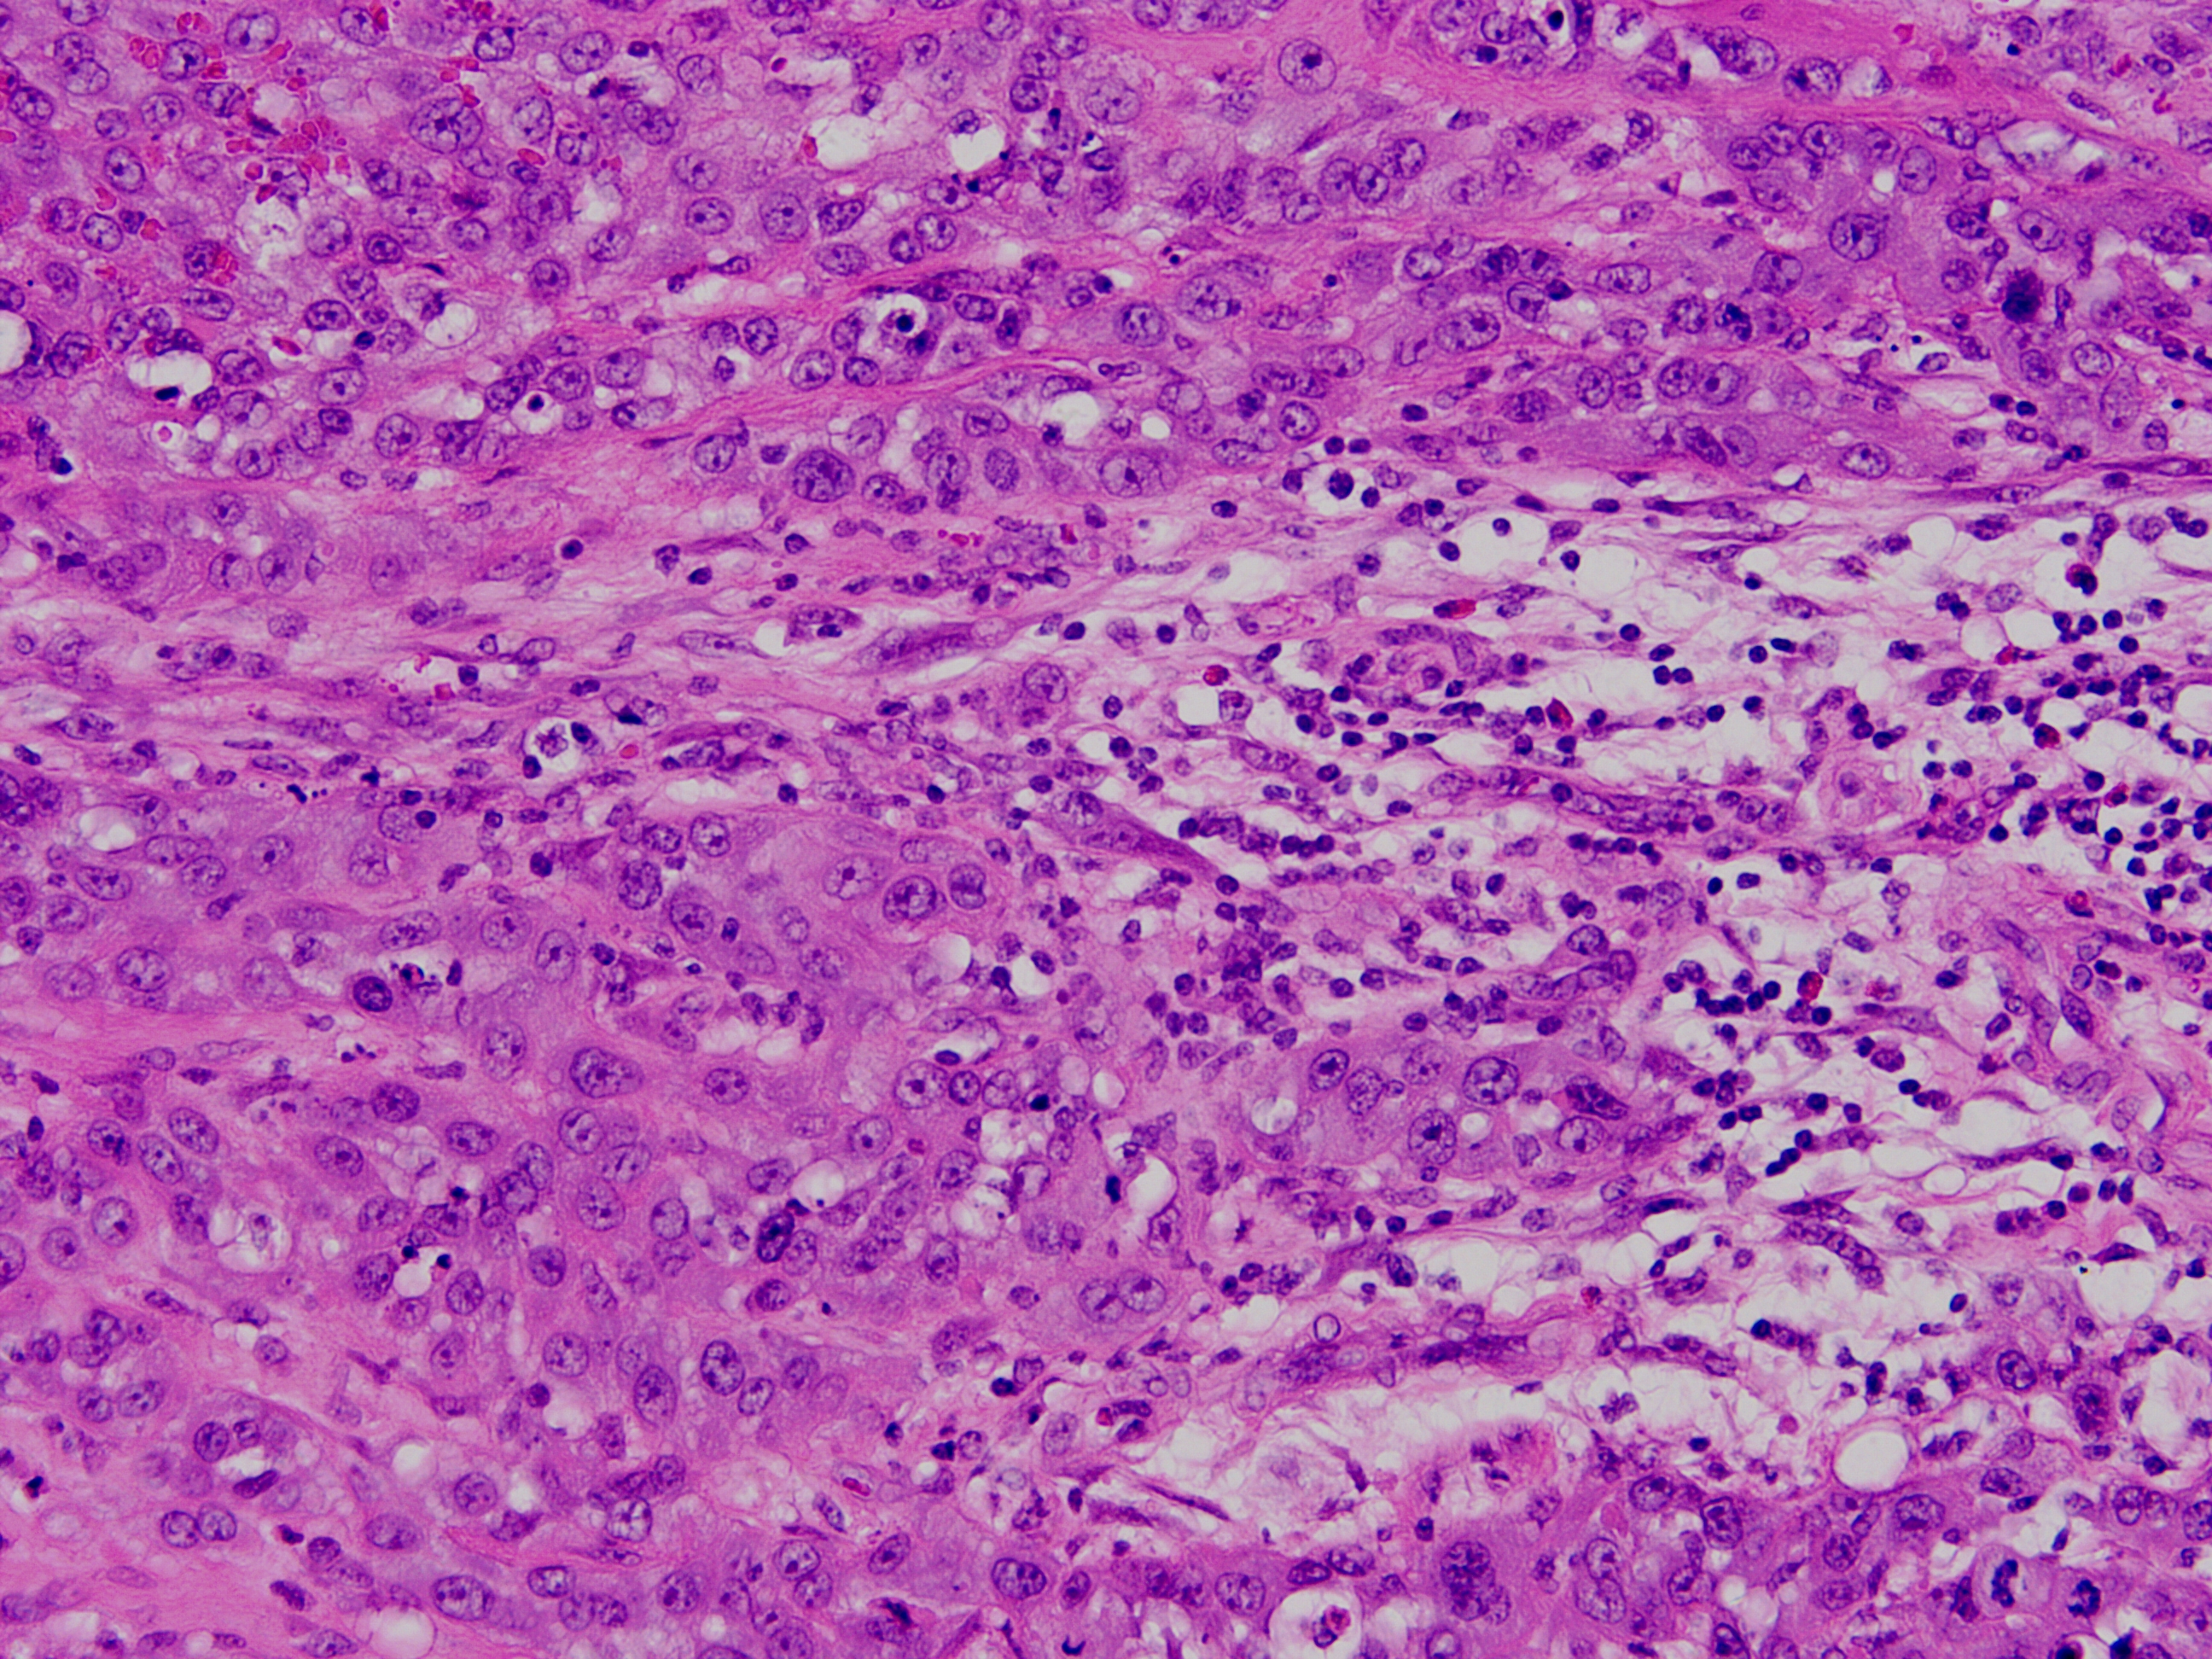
(H&E, total magnification 200×)
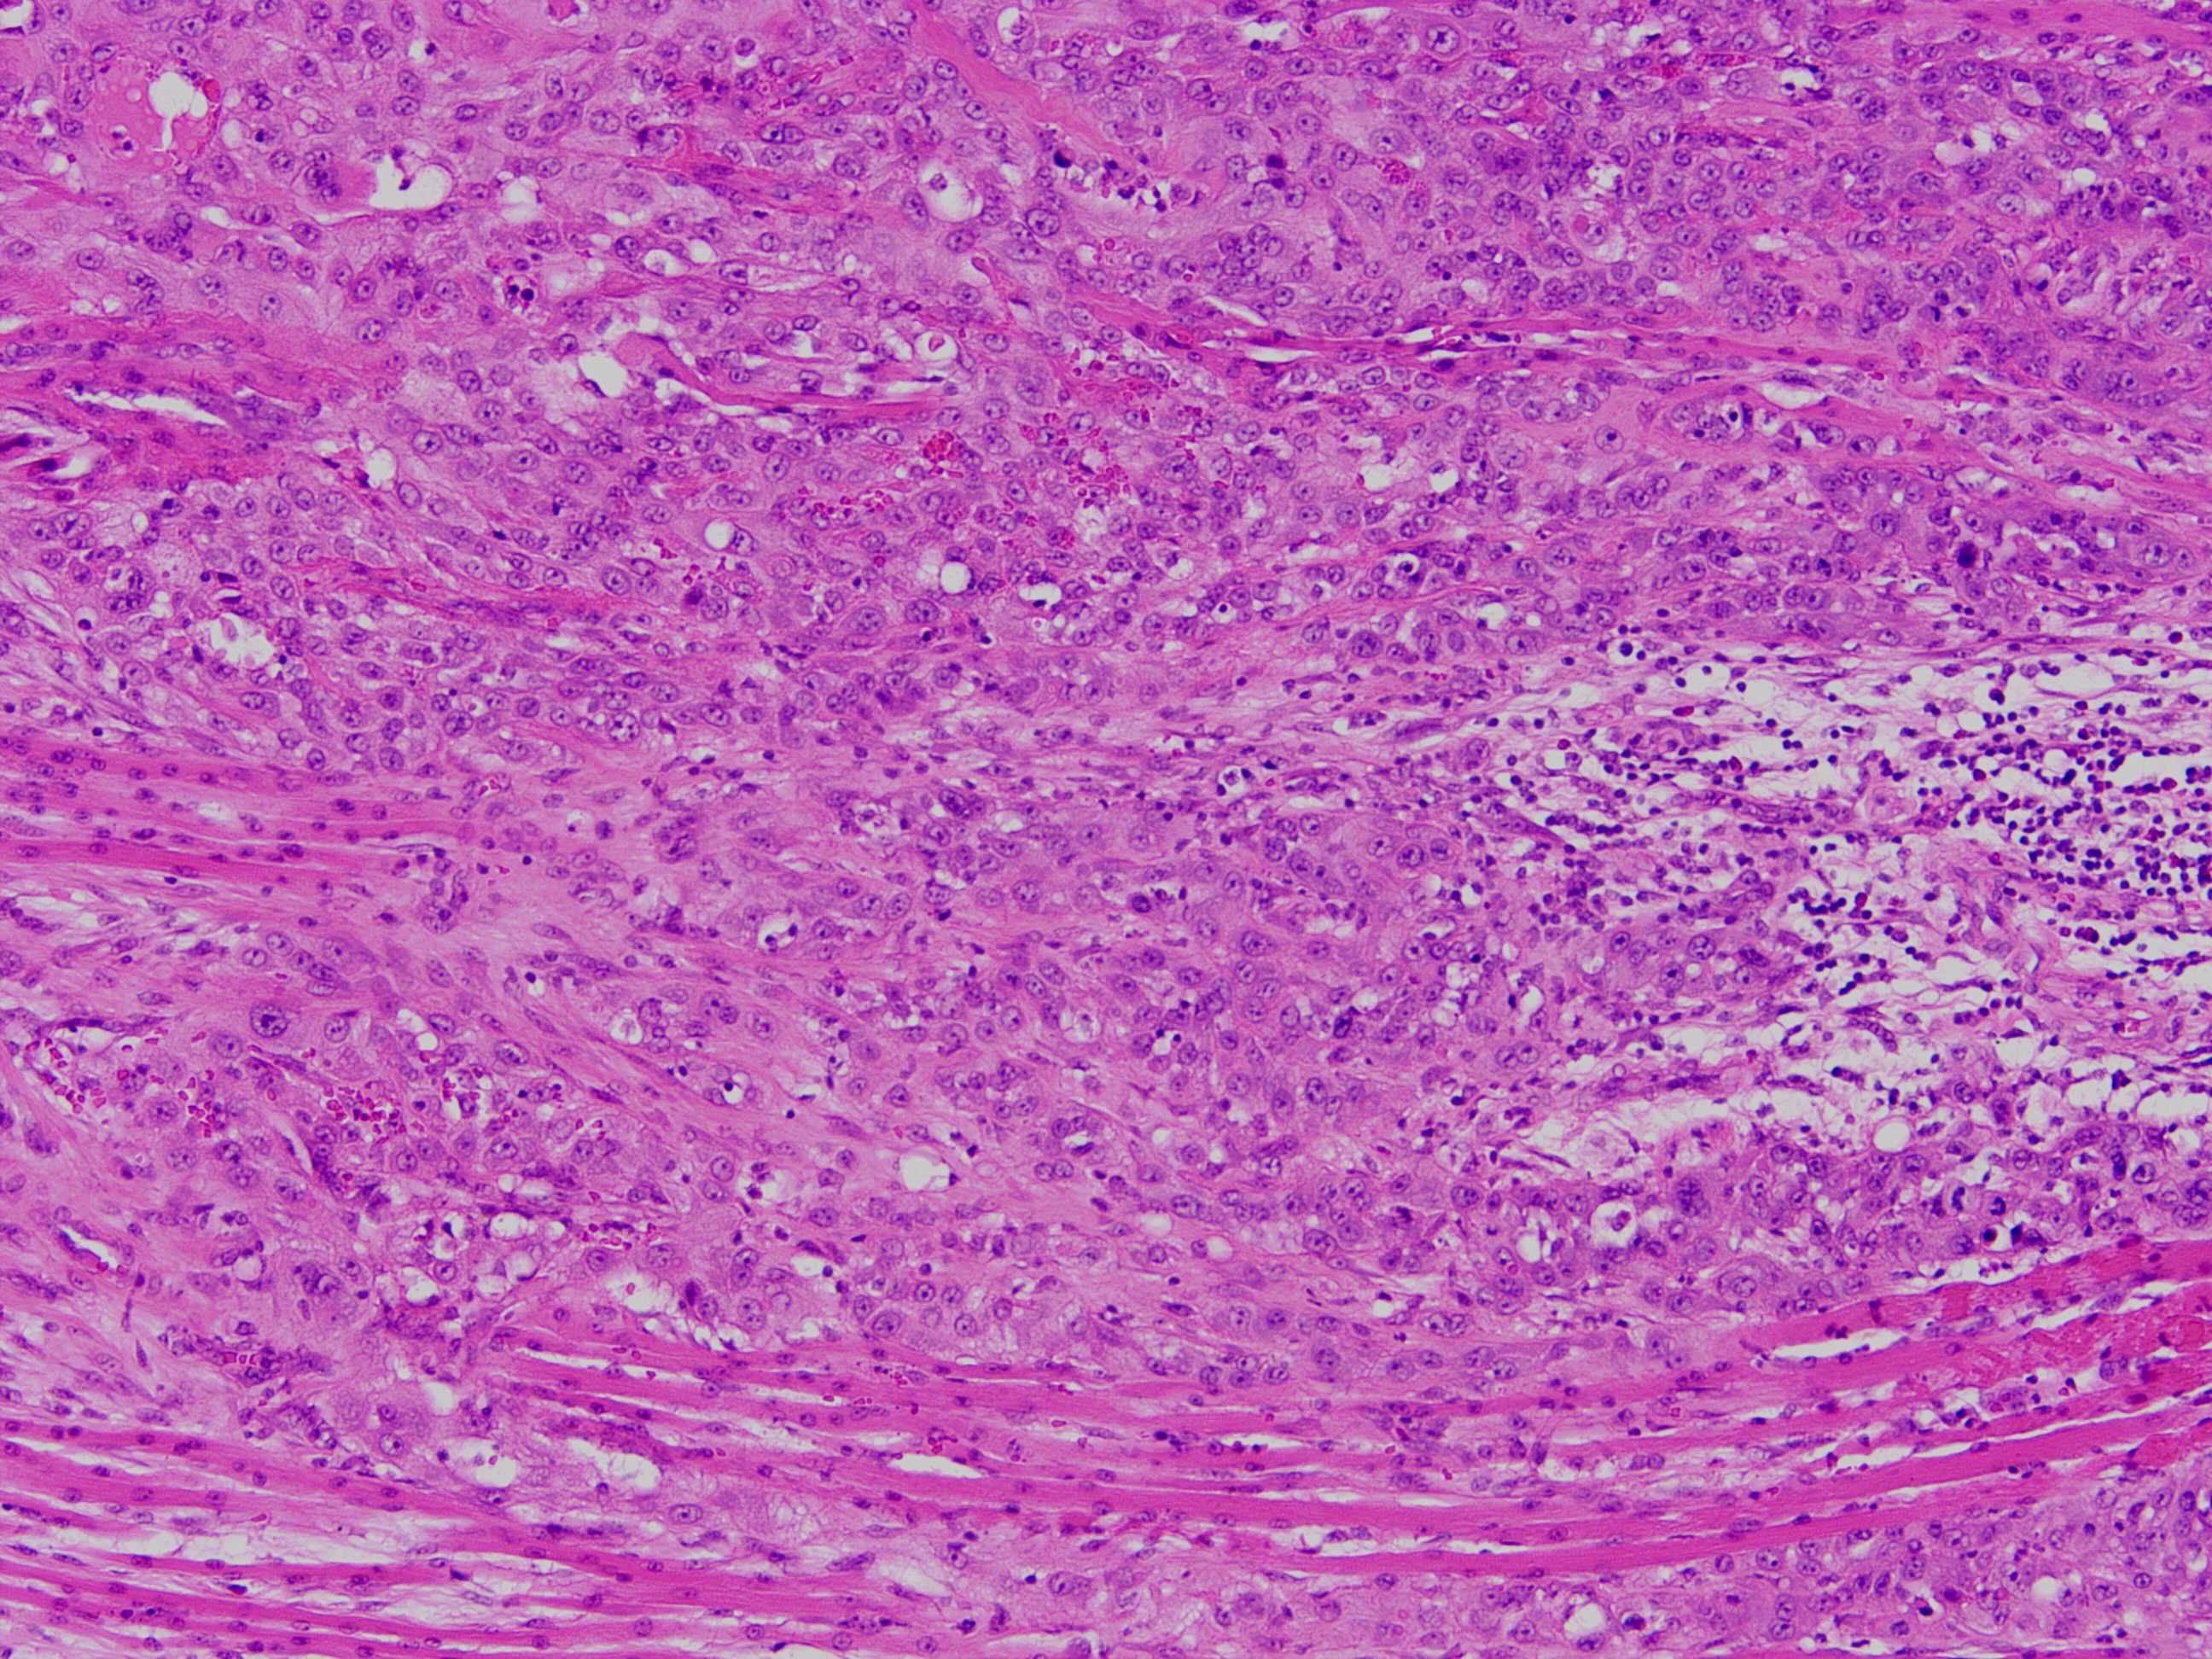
(H&E, total magnification 100×)
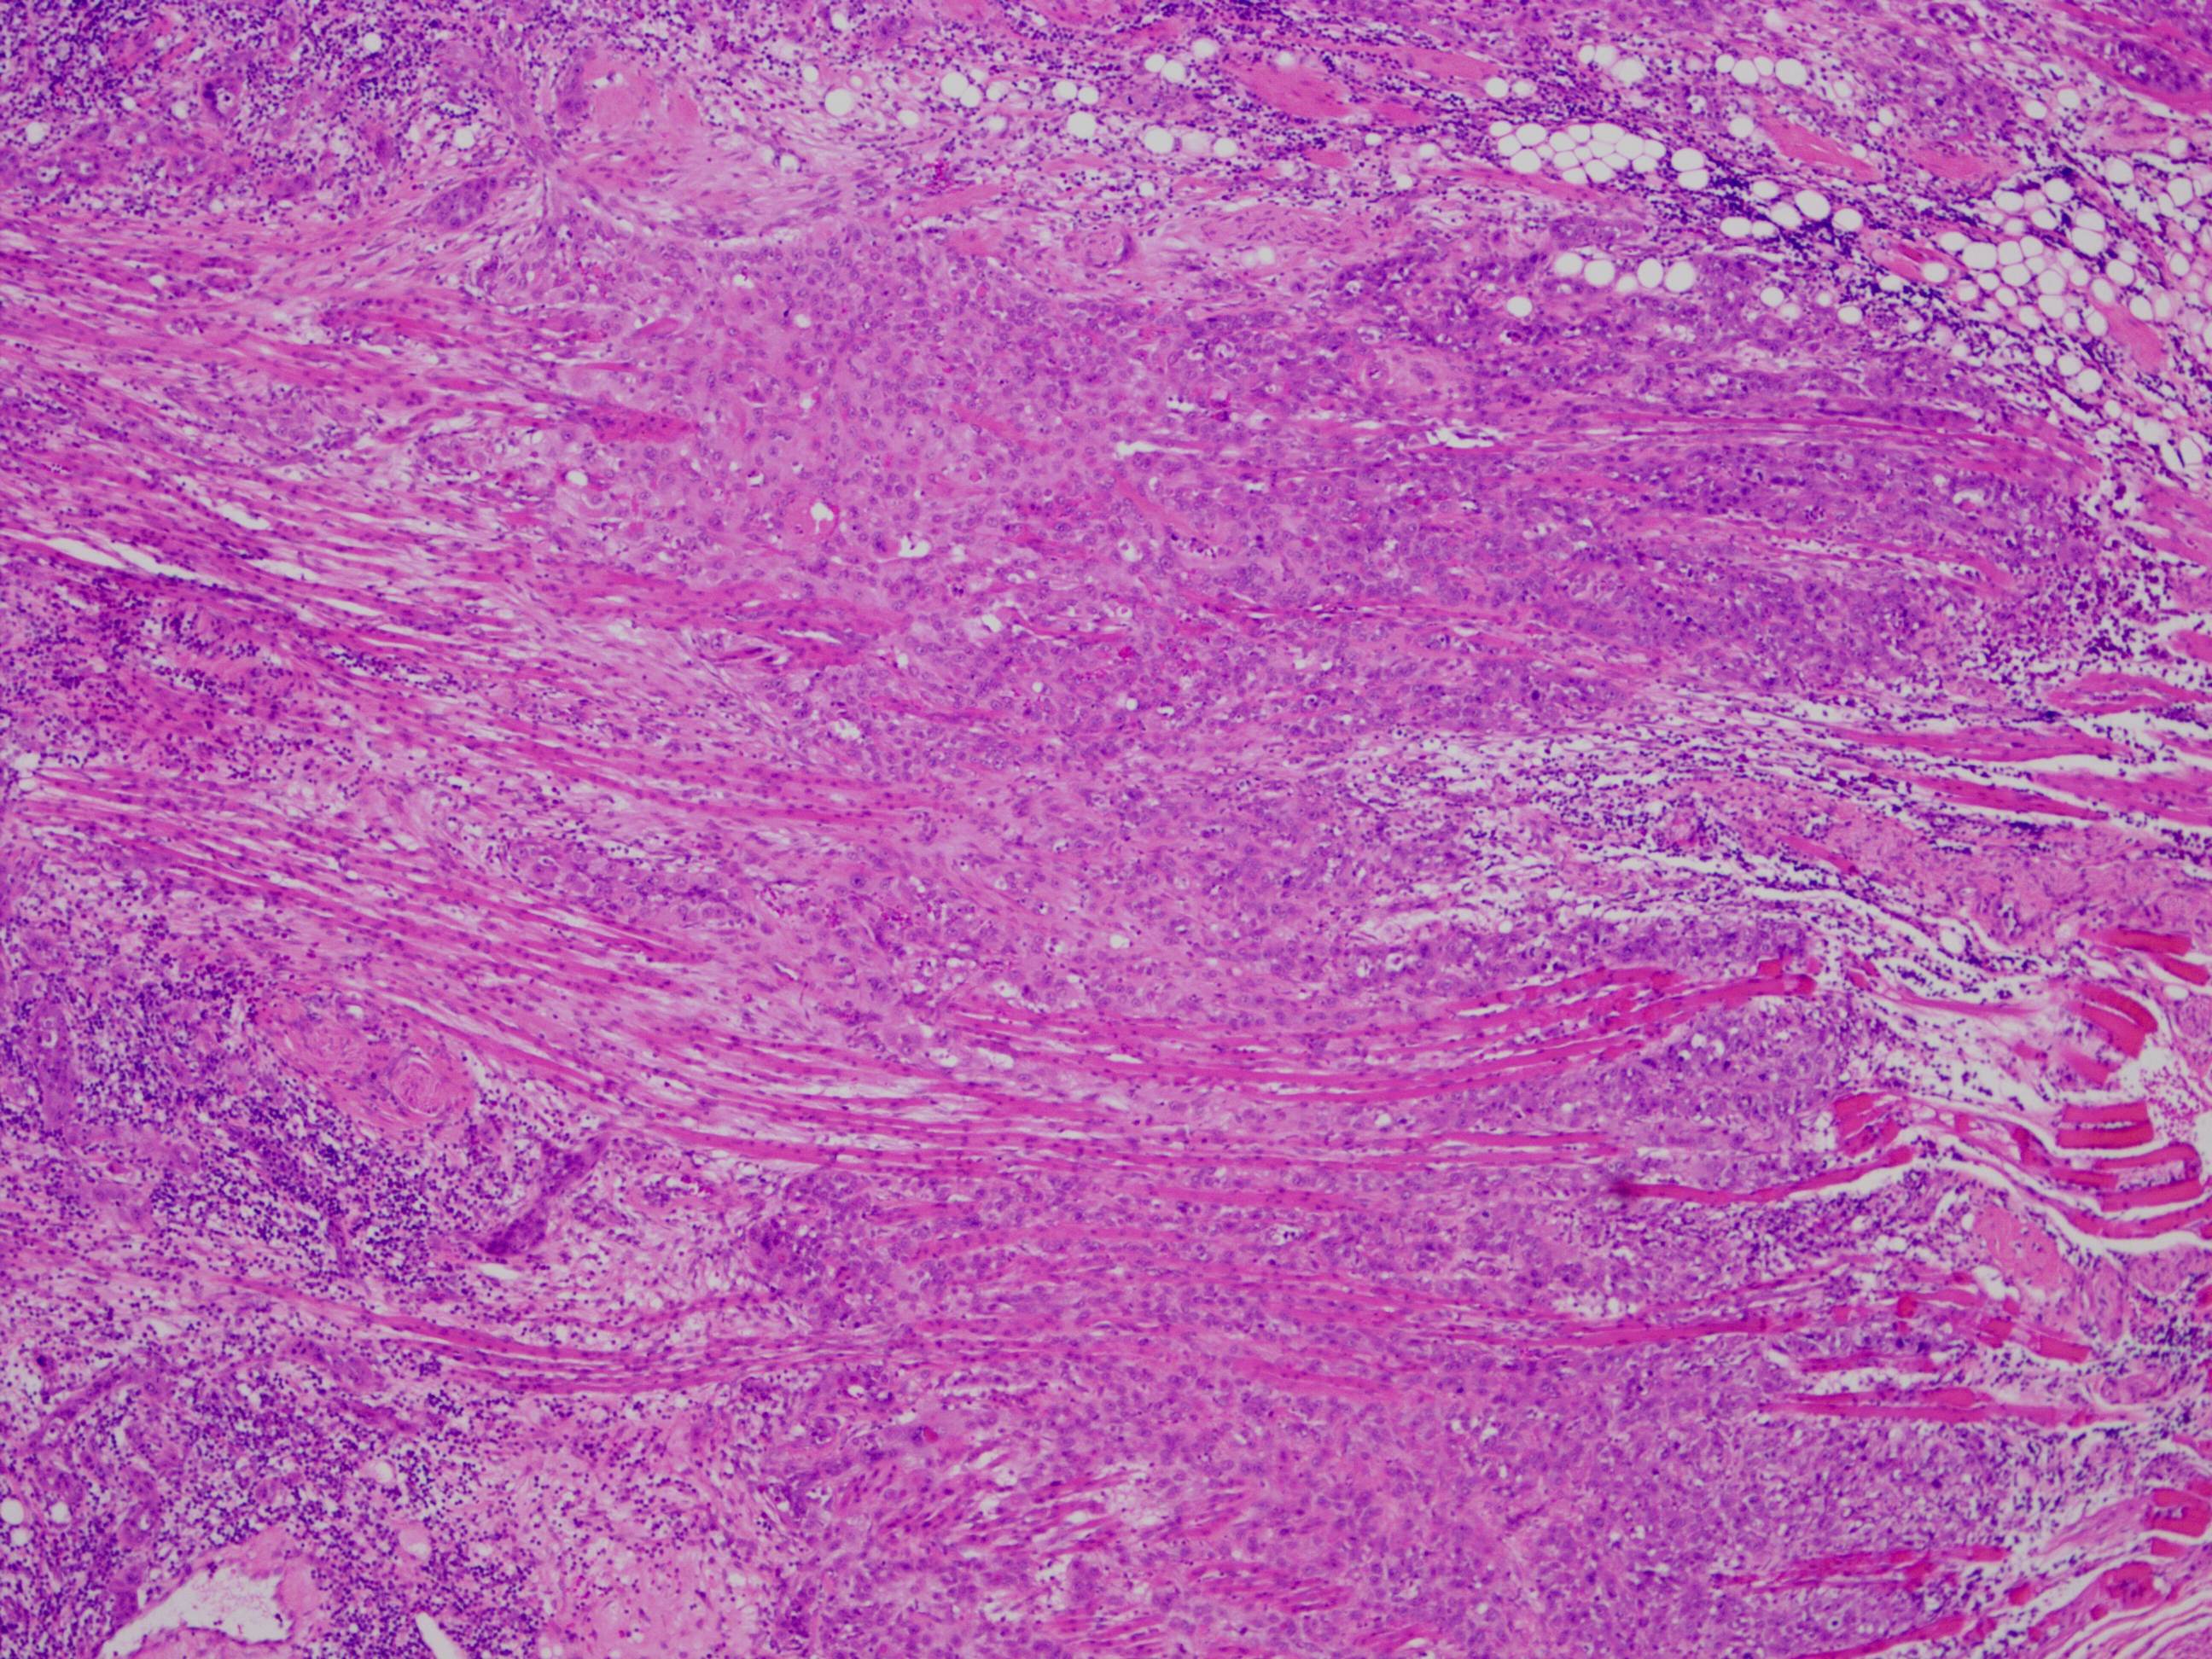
(H&E, total magnification 40×)
Formalin-fixed, paraffin-embedded tissue from the tongue, stained with H&E; three views of one area from the tumor.
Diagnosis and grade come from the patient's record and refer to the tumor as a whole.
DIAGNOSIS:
Oral squamous cell carcinoma, poorly differentiated.